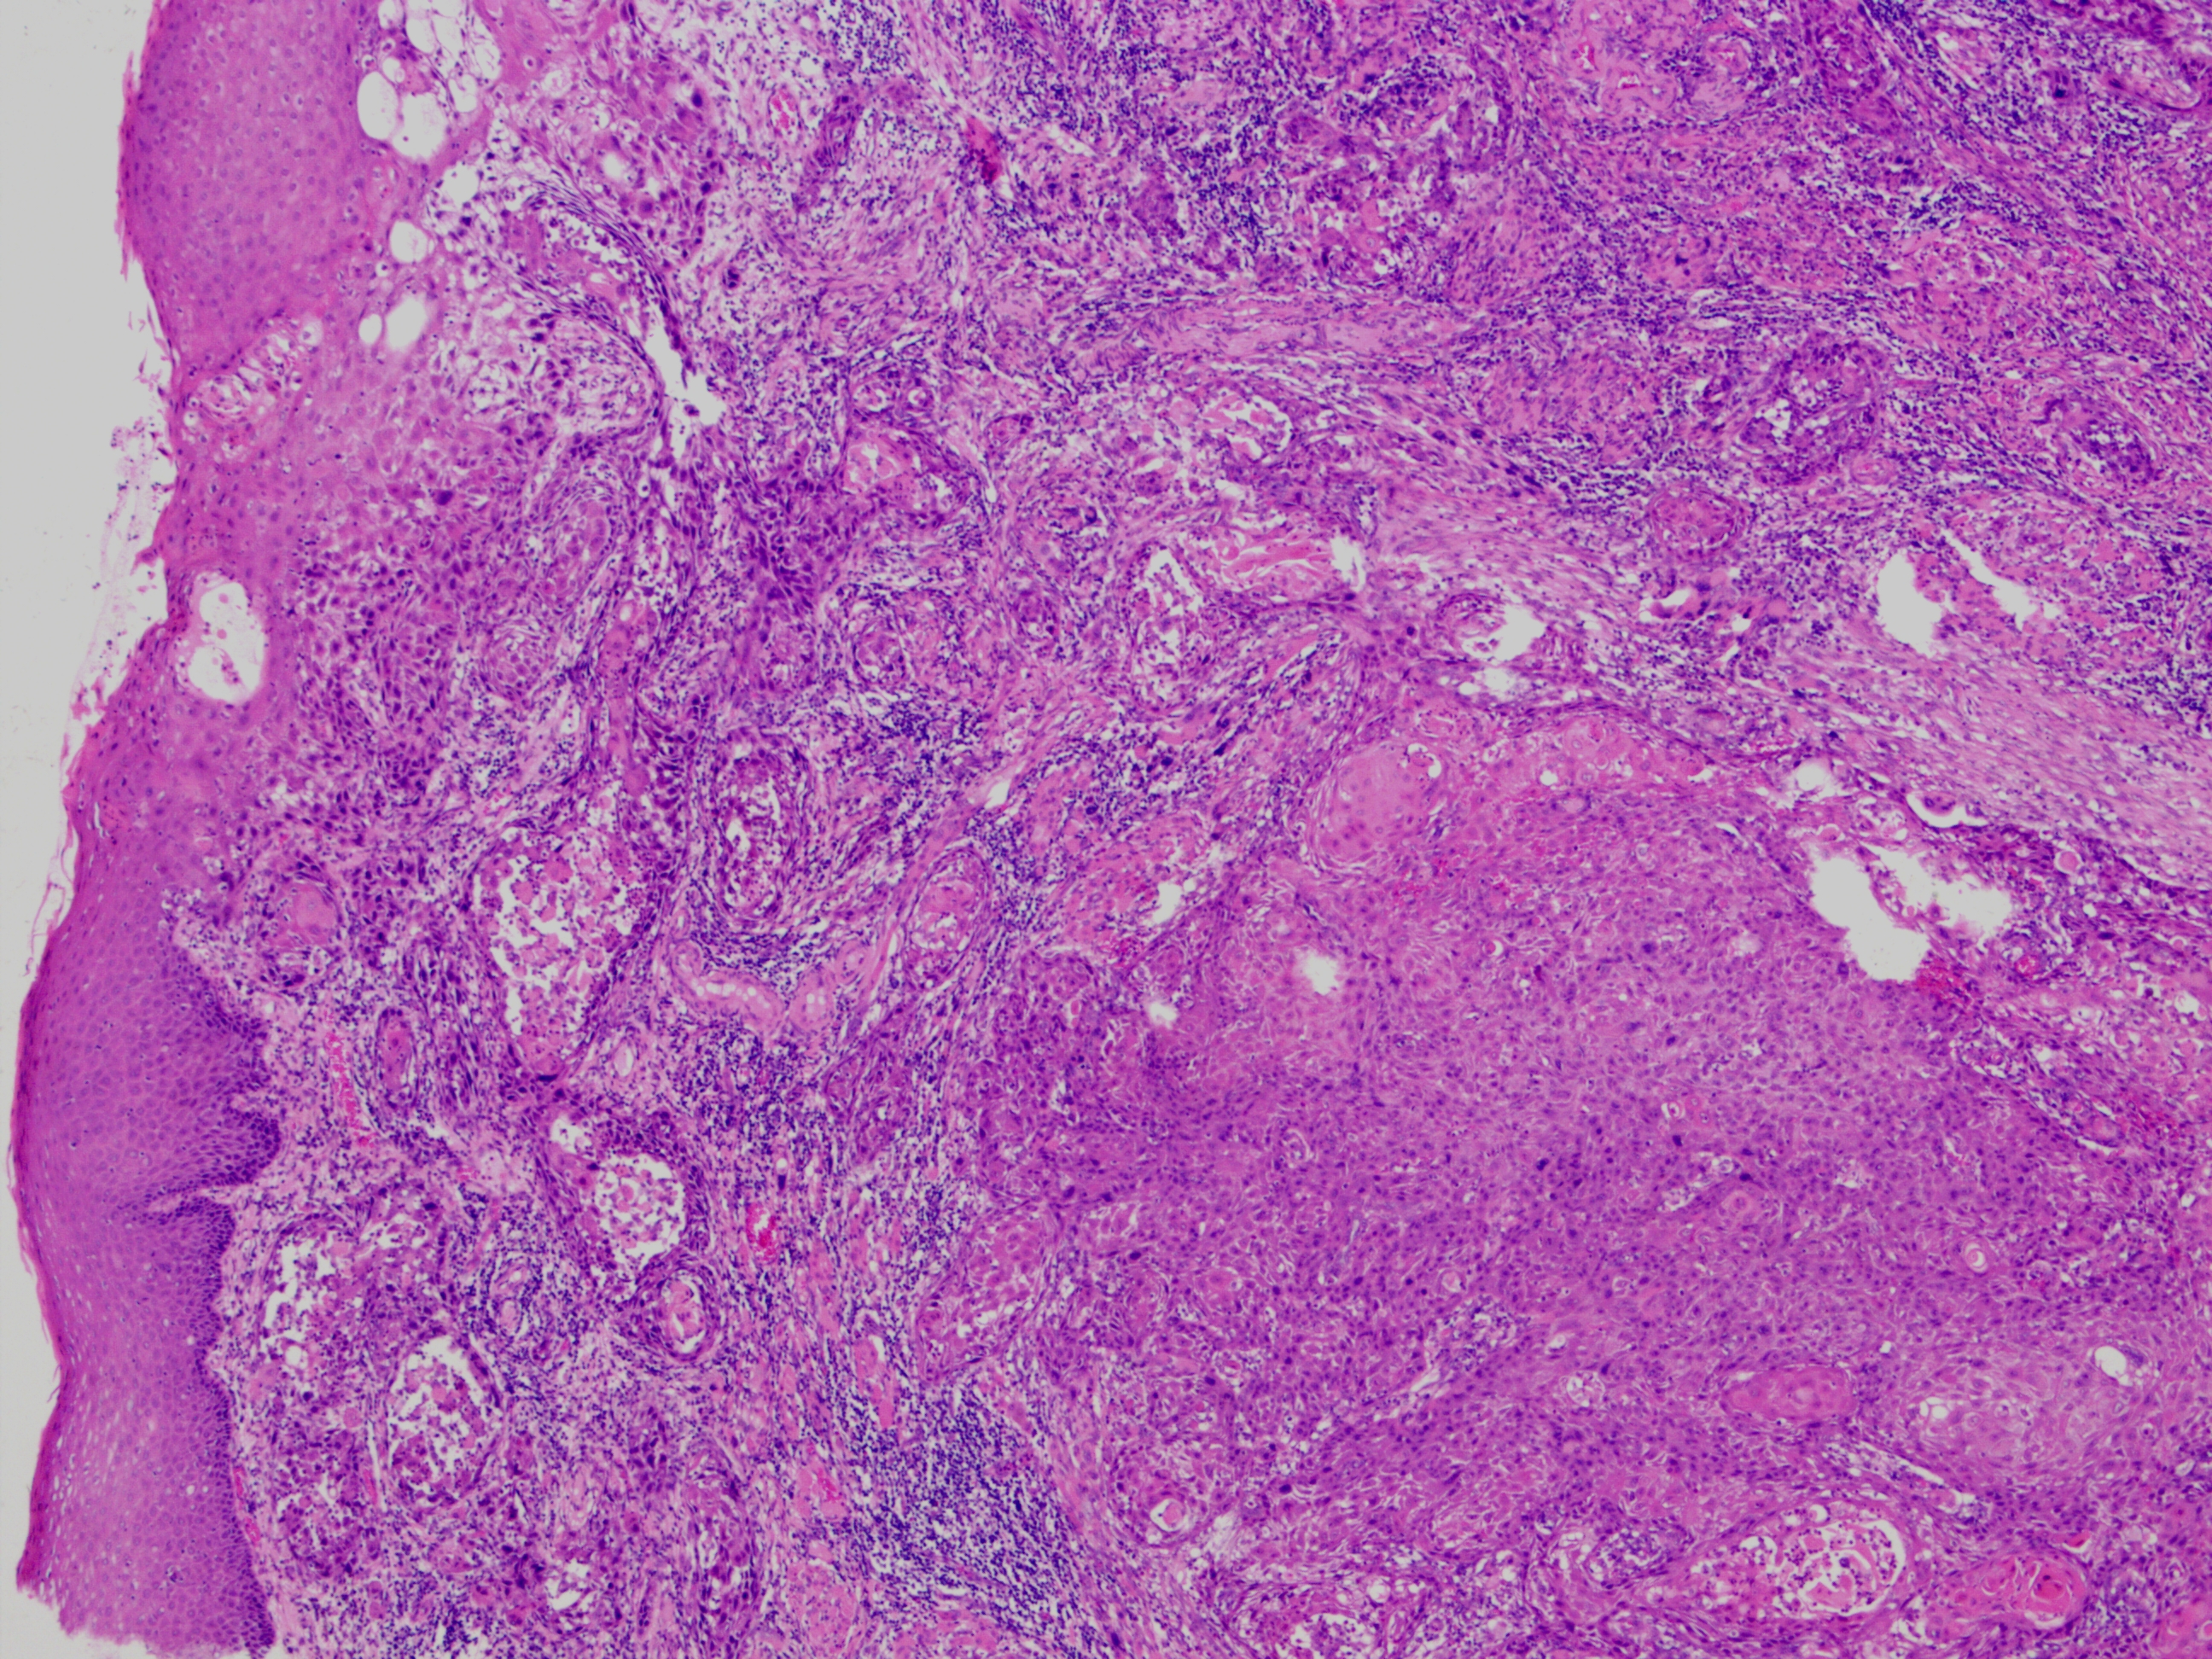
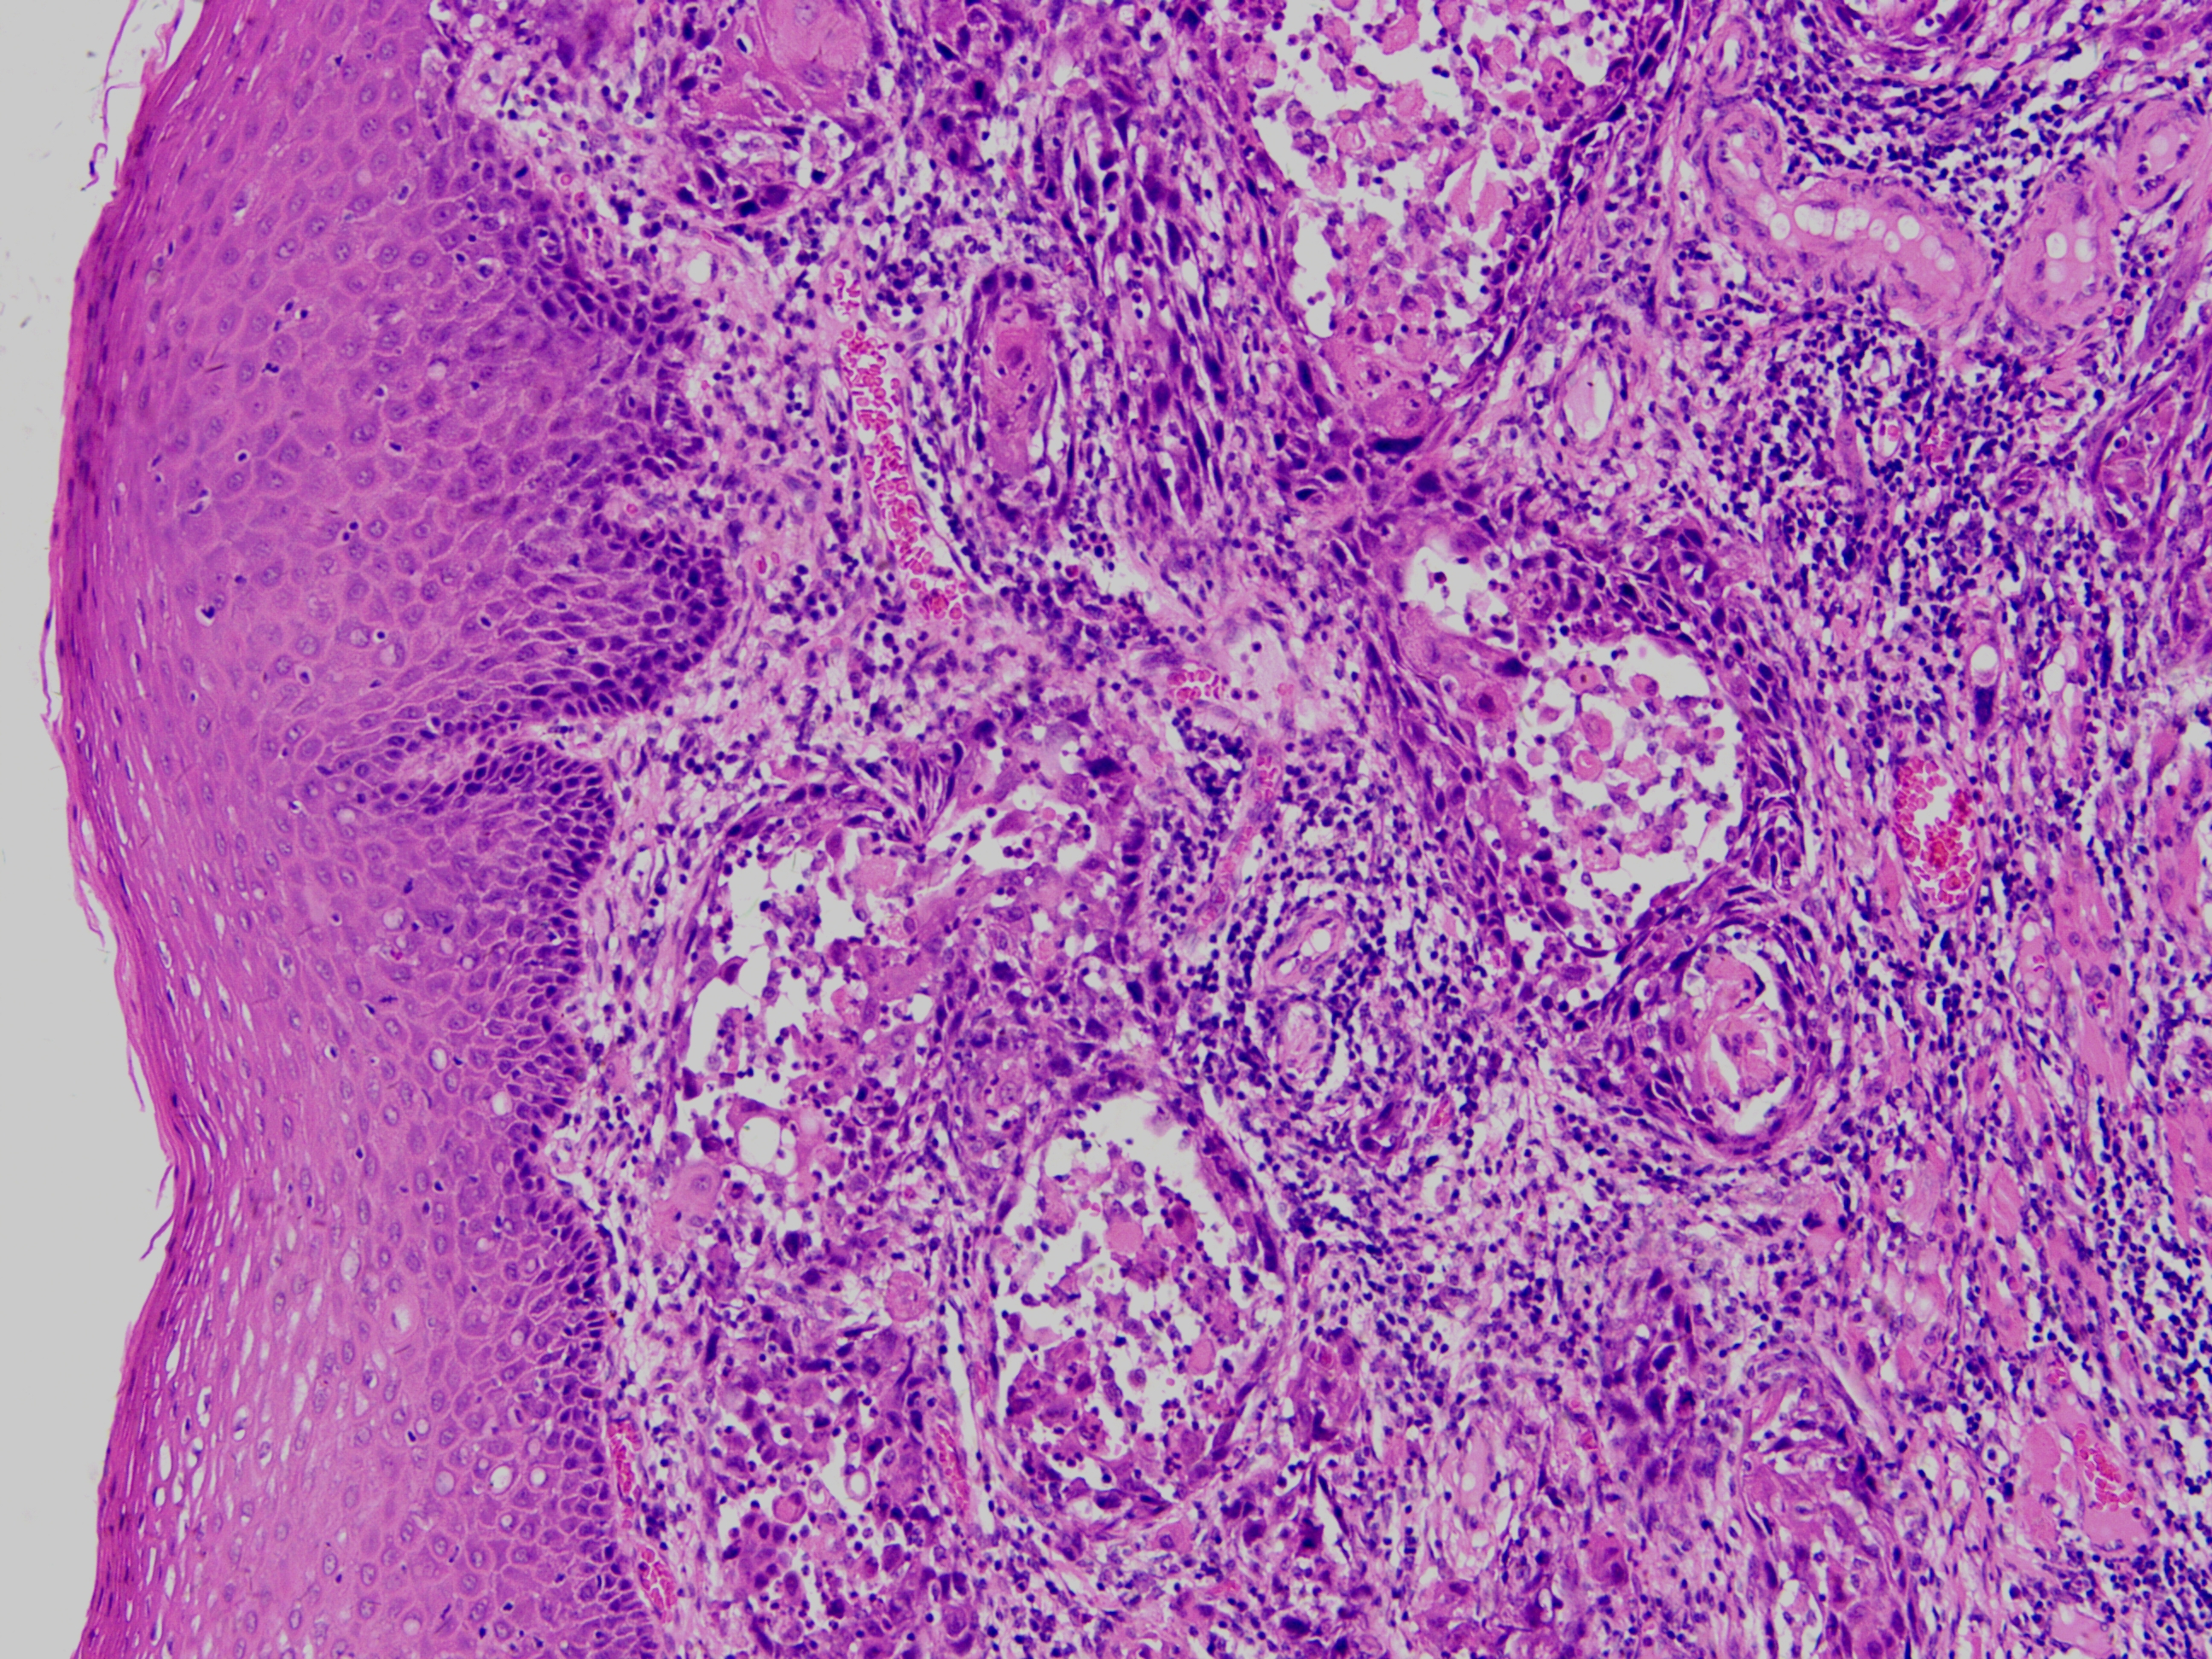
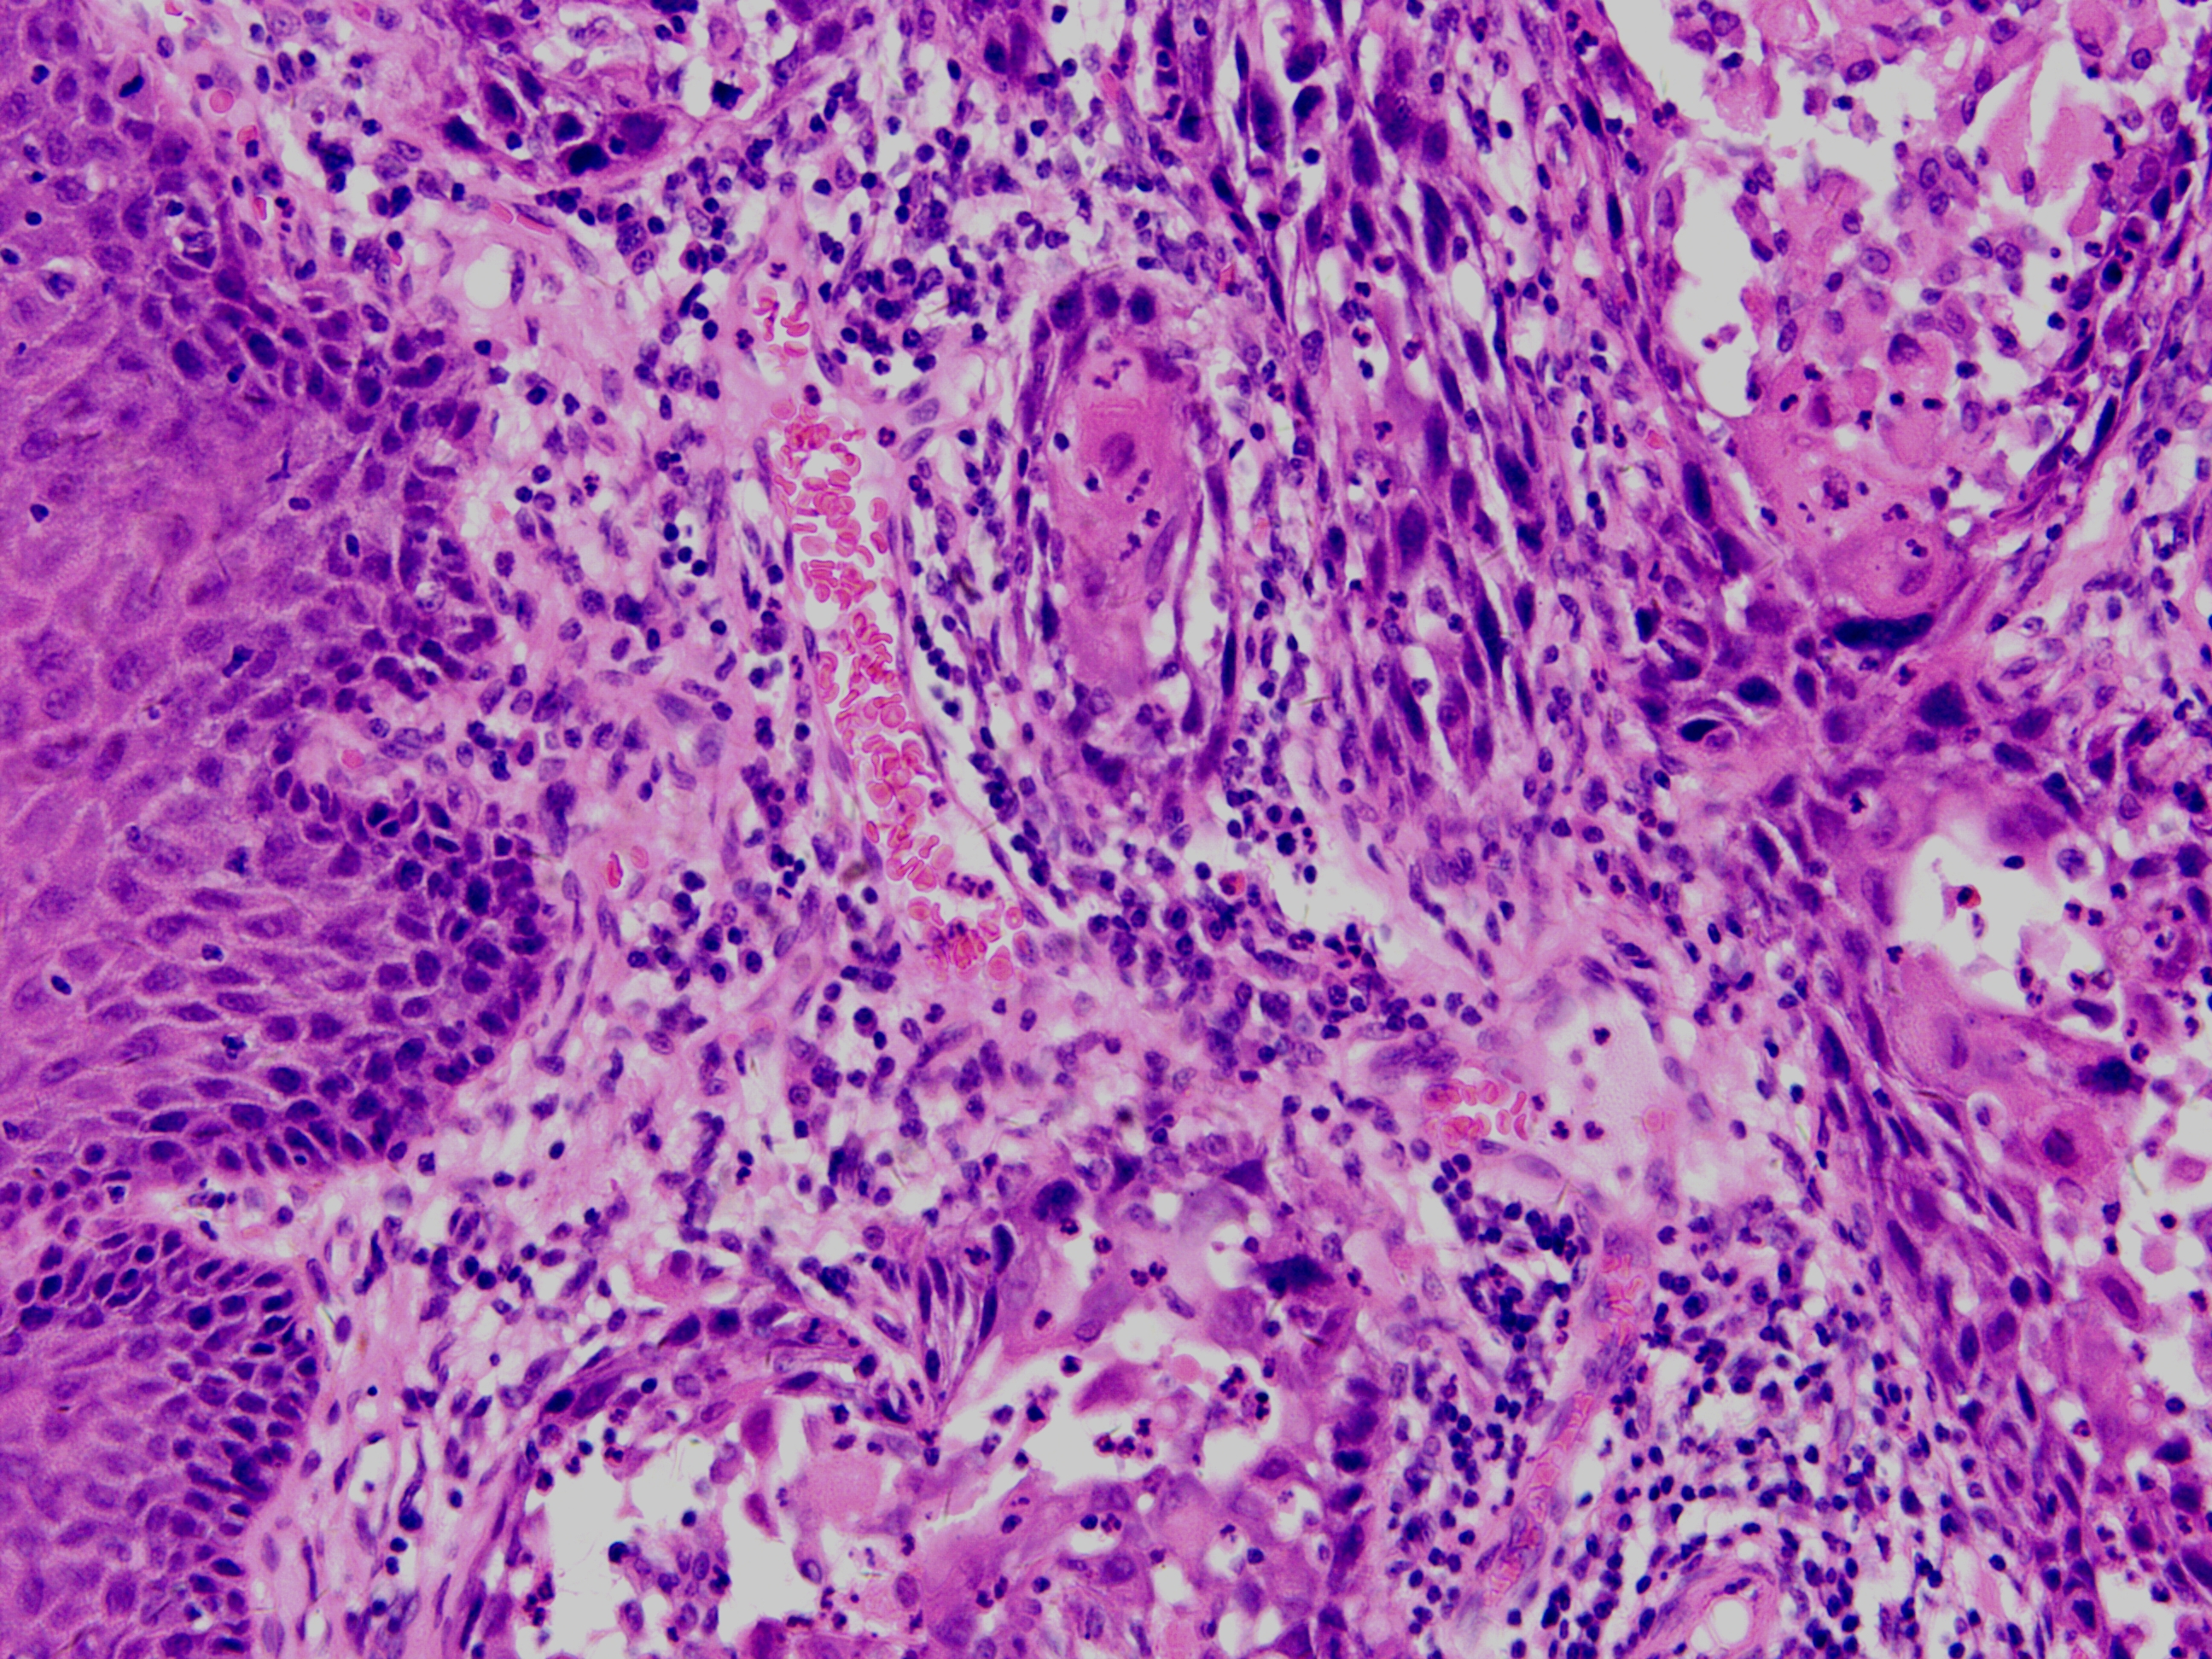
Hematoxylin and eosin section from the tongue, with the tumor photographed through the microscope at total magnifications of 40×, 100× and 200×, in that order.
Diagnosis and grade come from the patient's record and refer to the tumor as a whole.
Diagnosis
Moderately differentiated squamous cell carcinoma (G2).